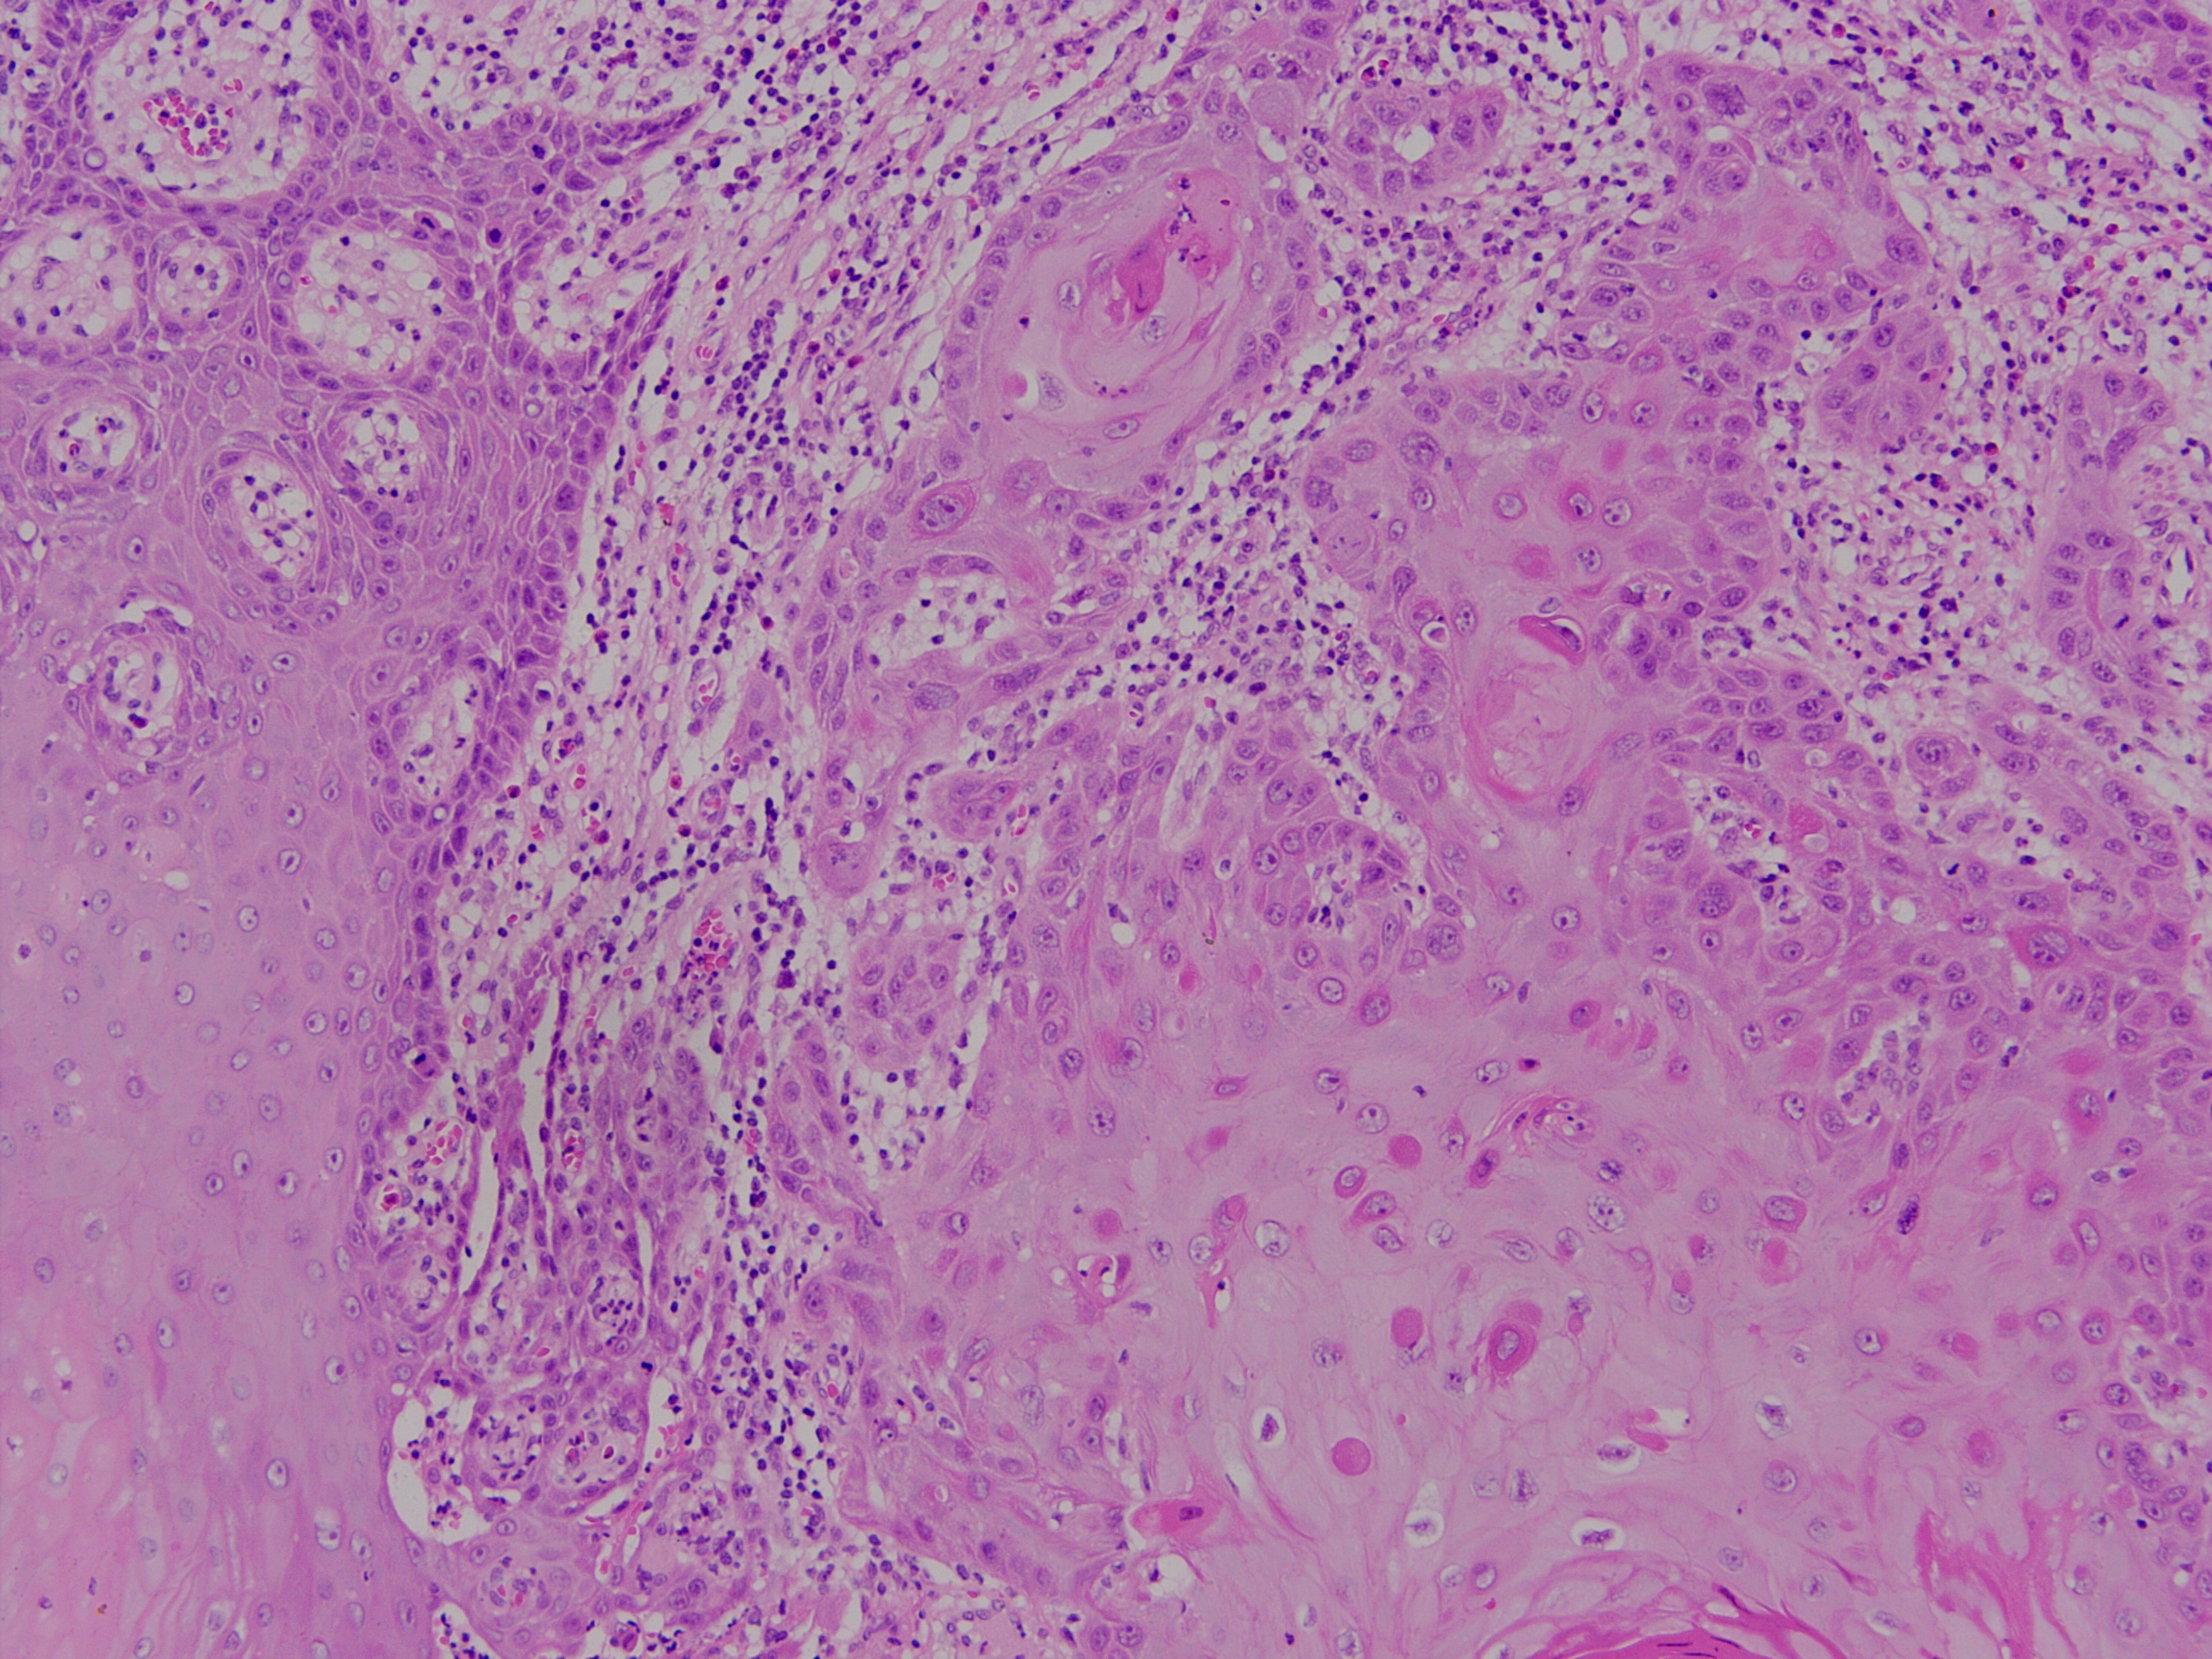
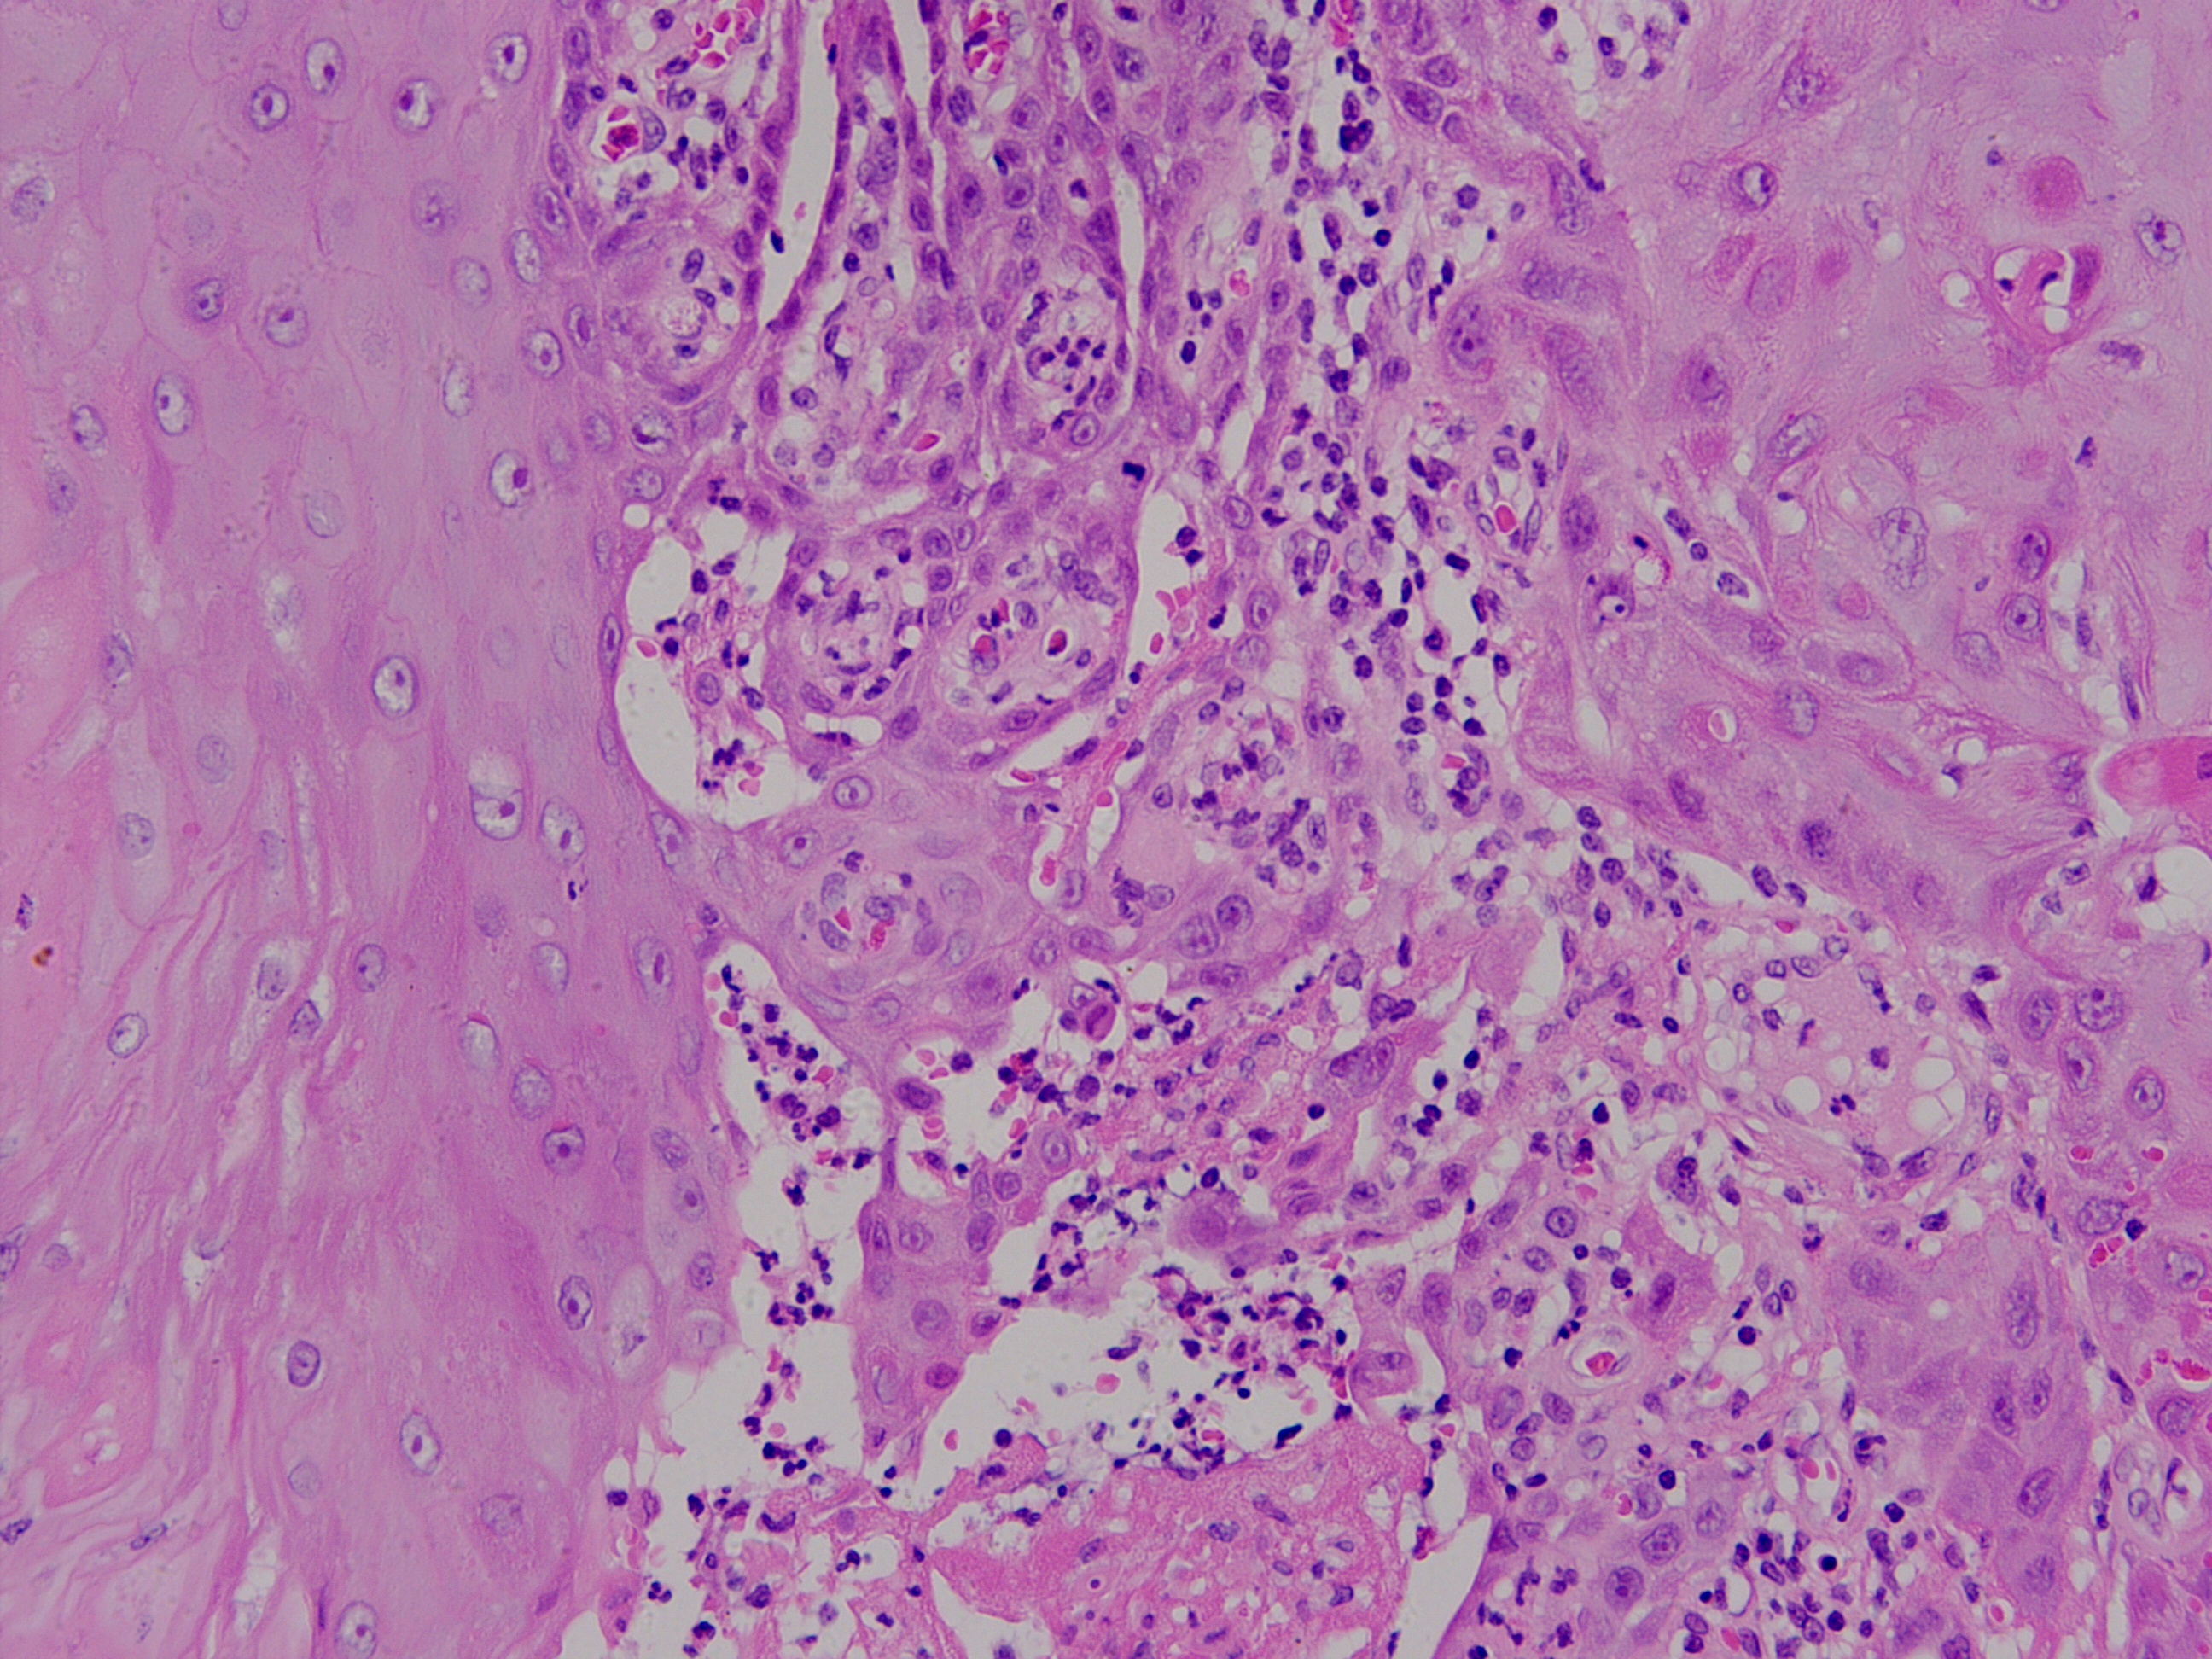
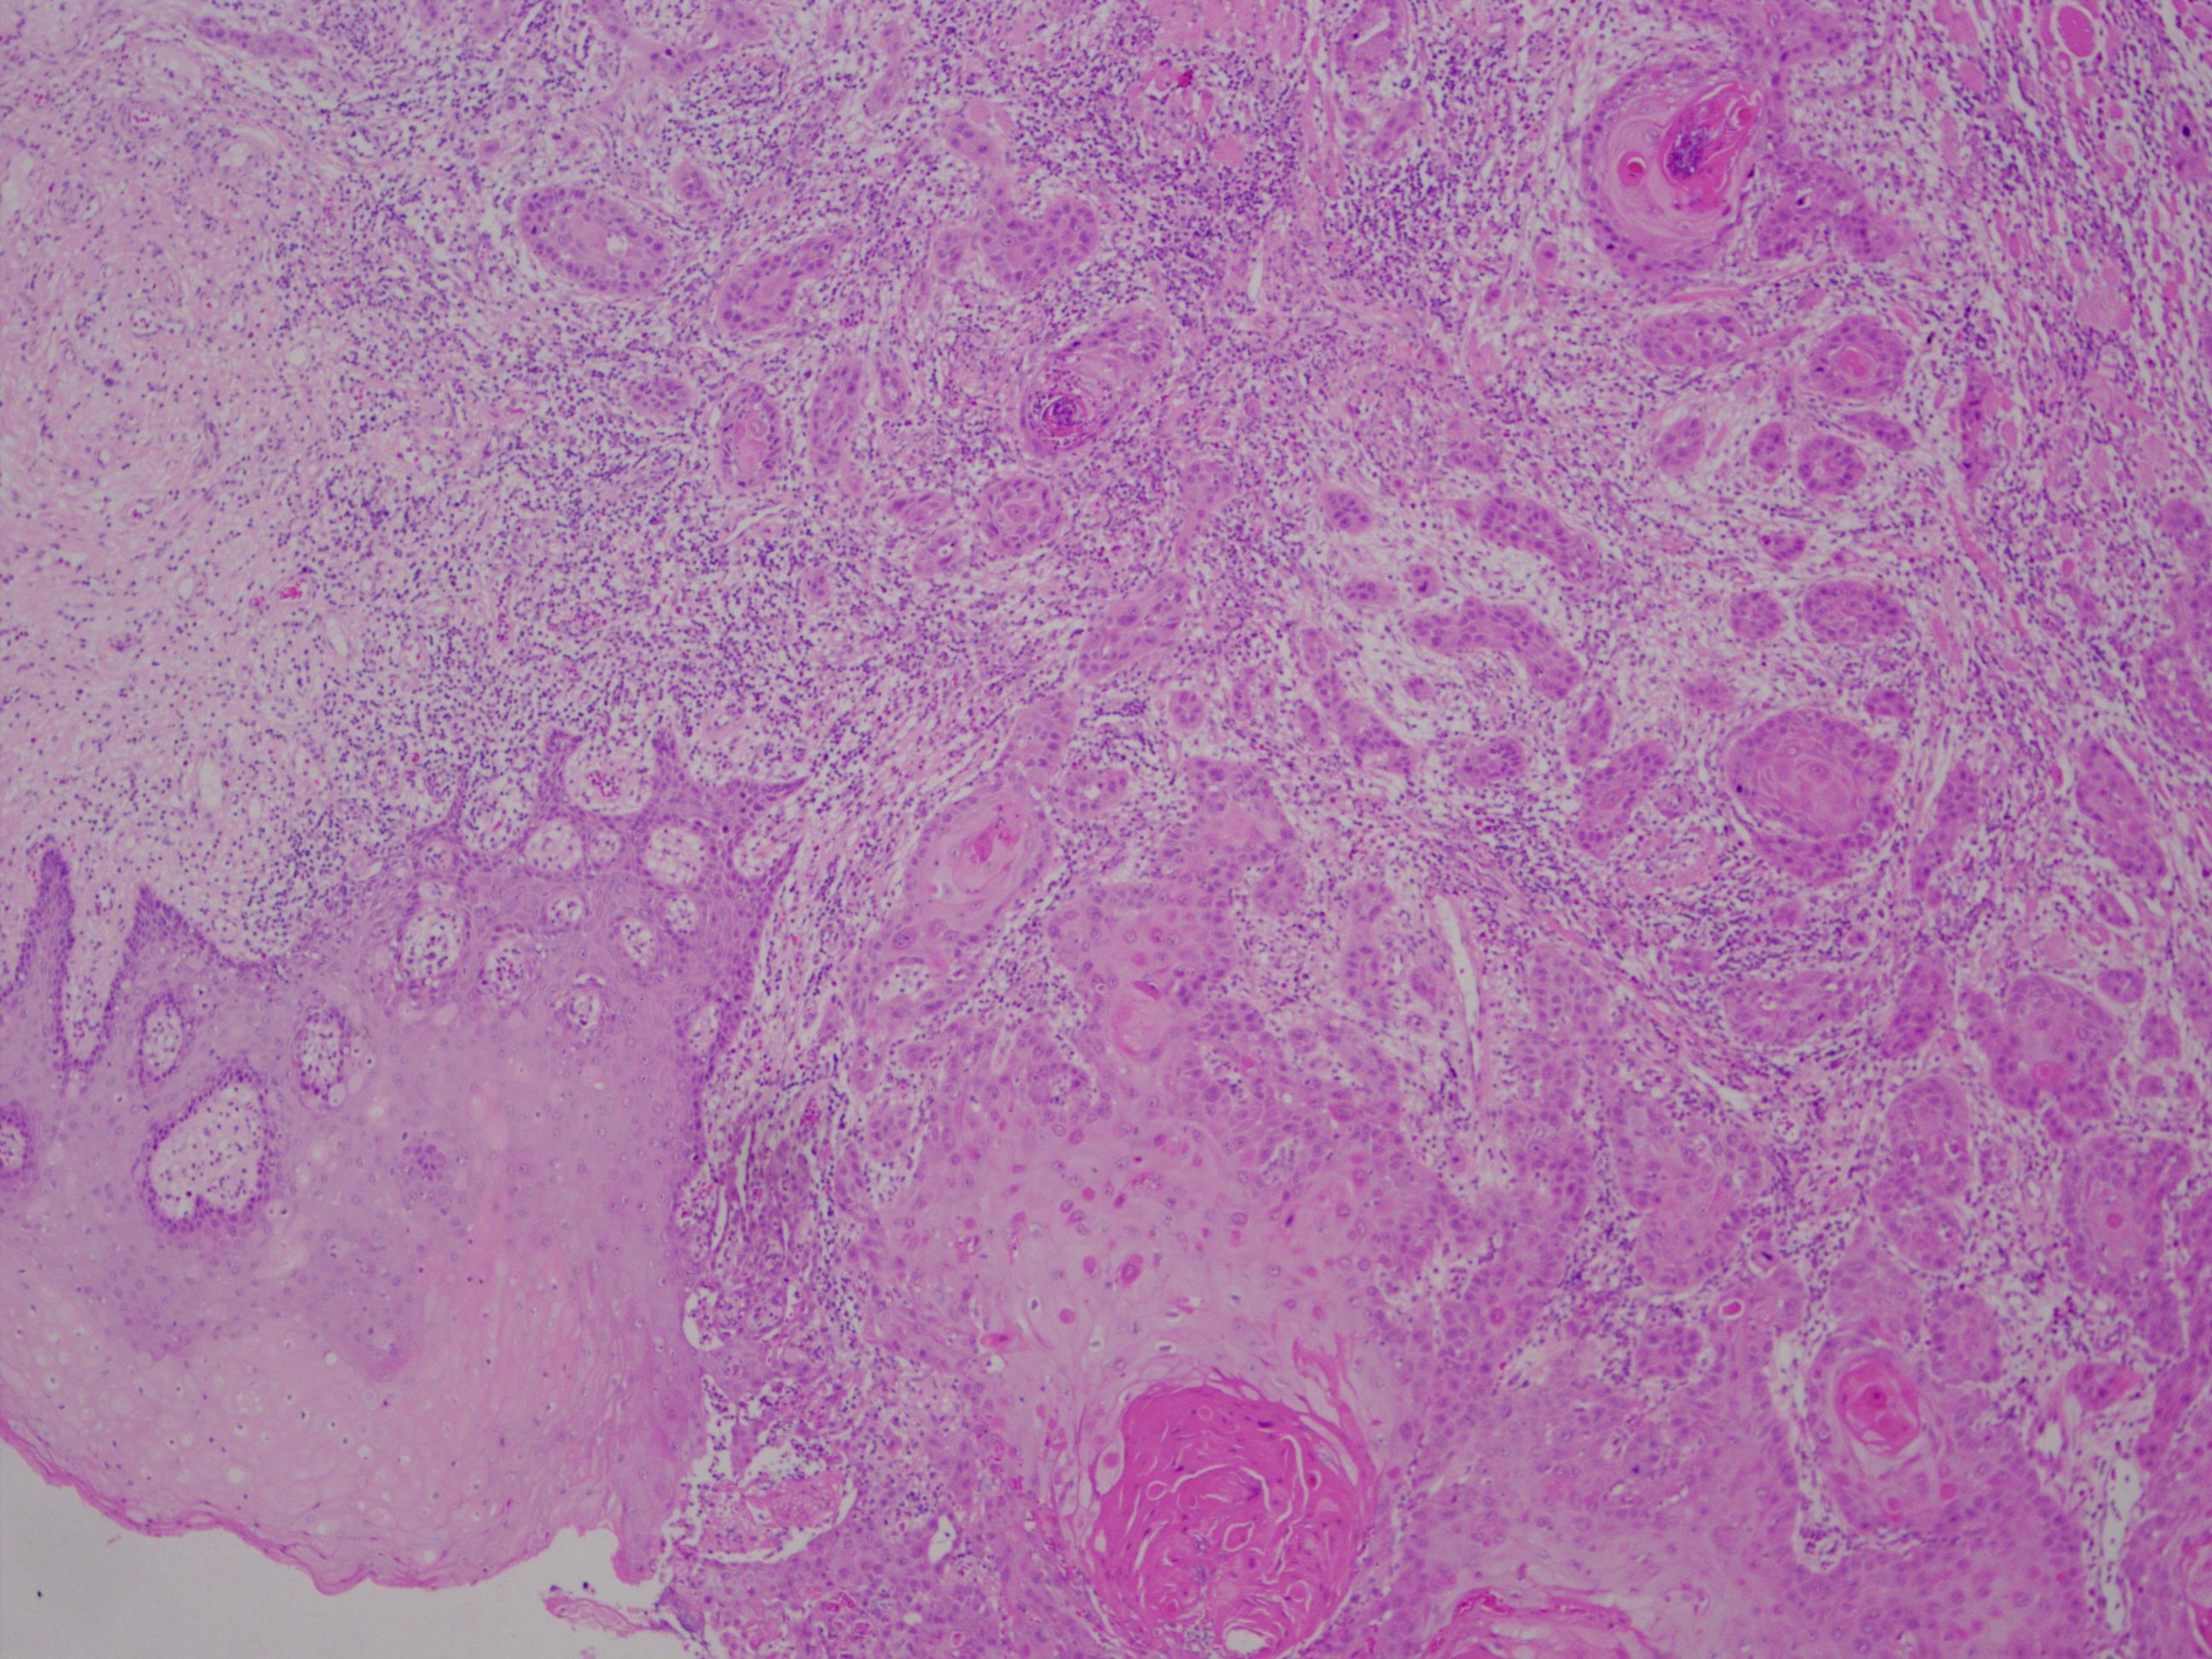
H&E section from the tongue showing the tumor with objectives of 10×, 20× and 4×, in that order.
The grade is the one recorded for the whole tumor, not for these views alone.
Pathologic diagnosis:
Well differentiated oral squamous cell carcinoma.